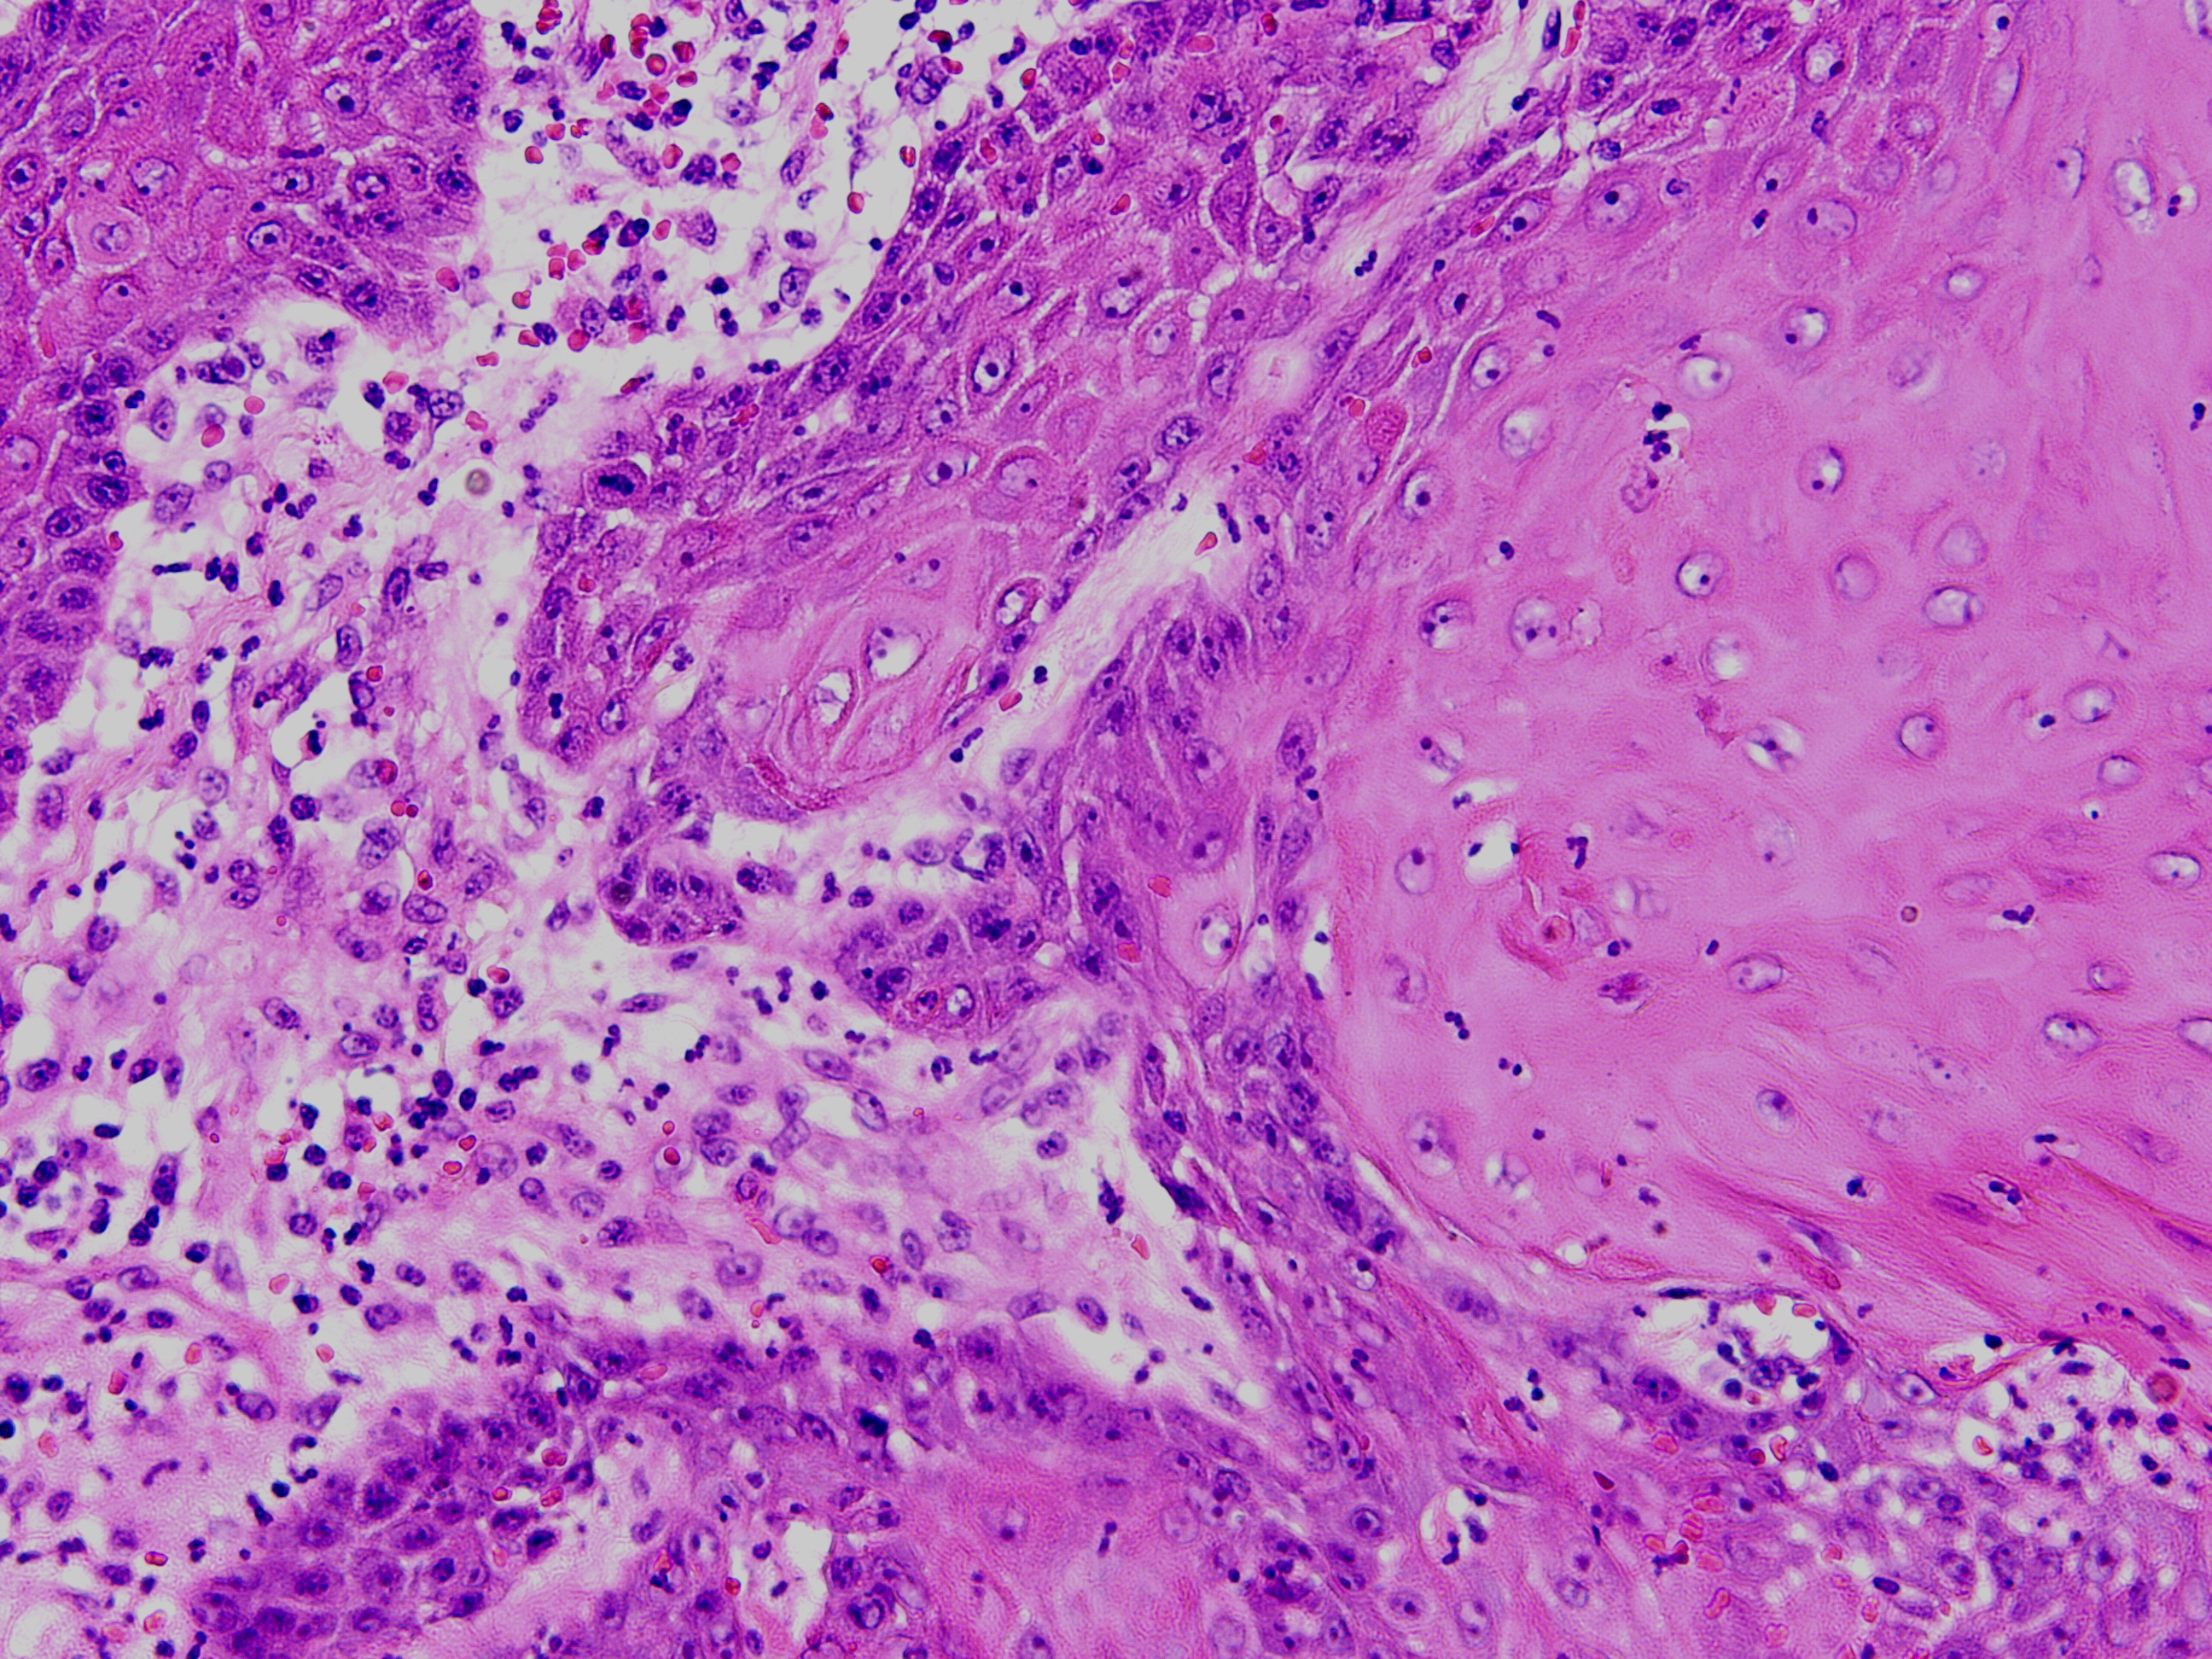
View 1: ×200.
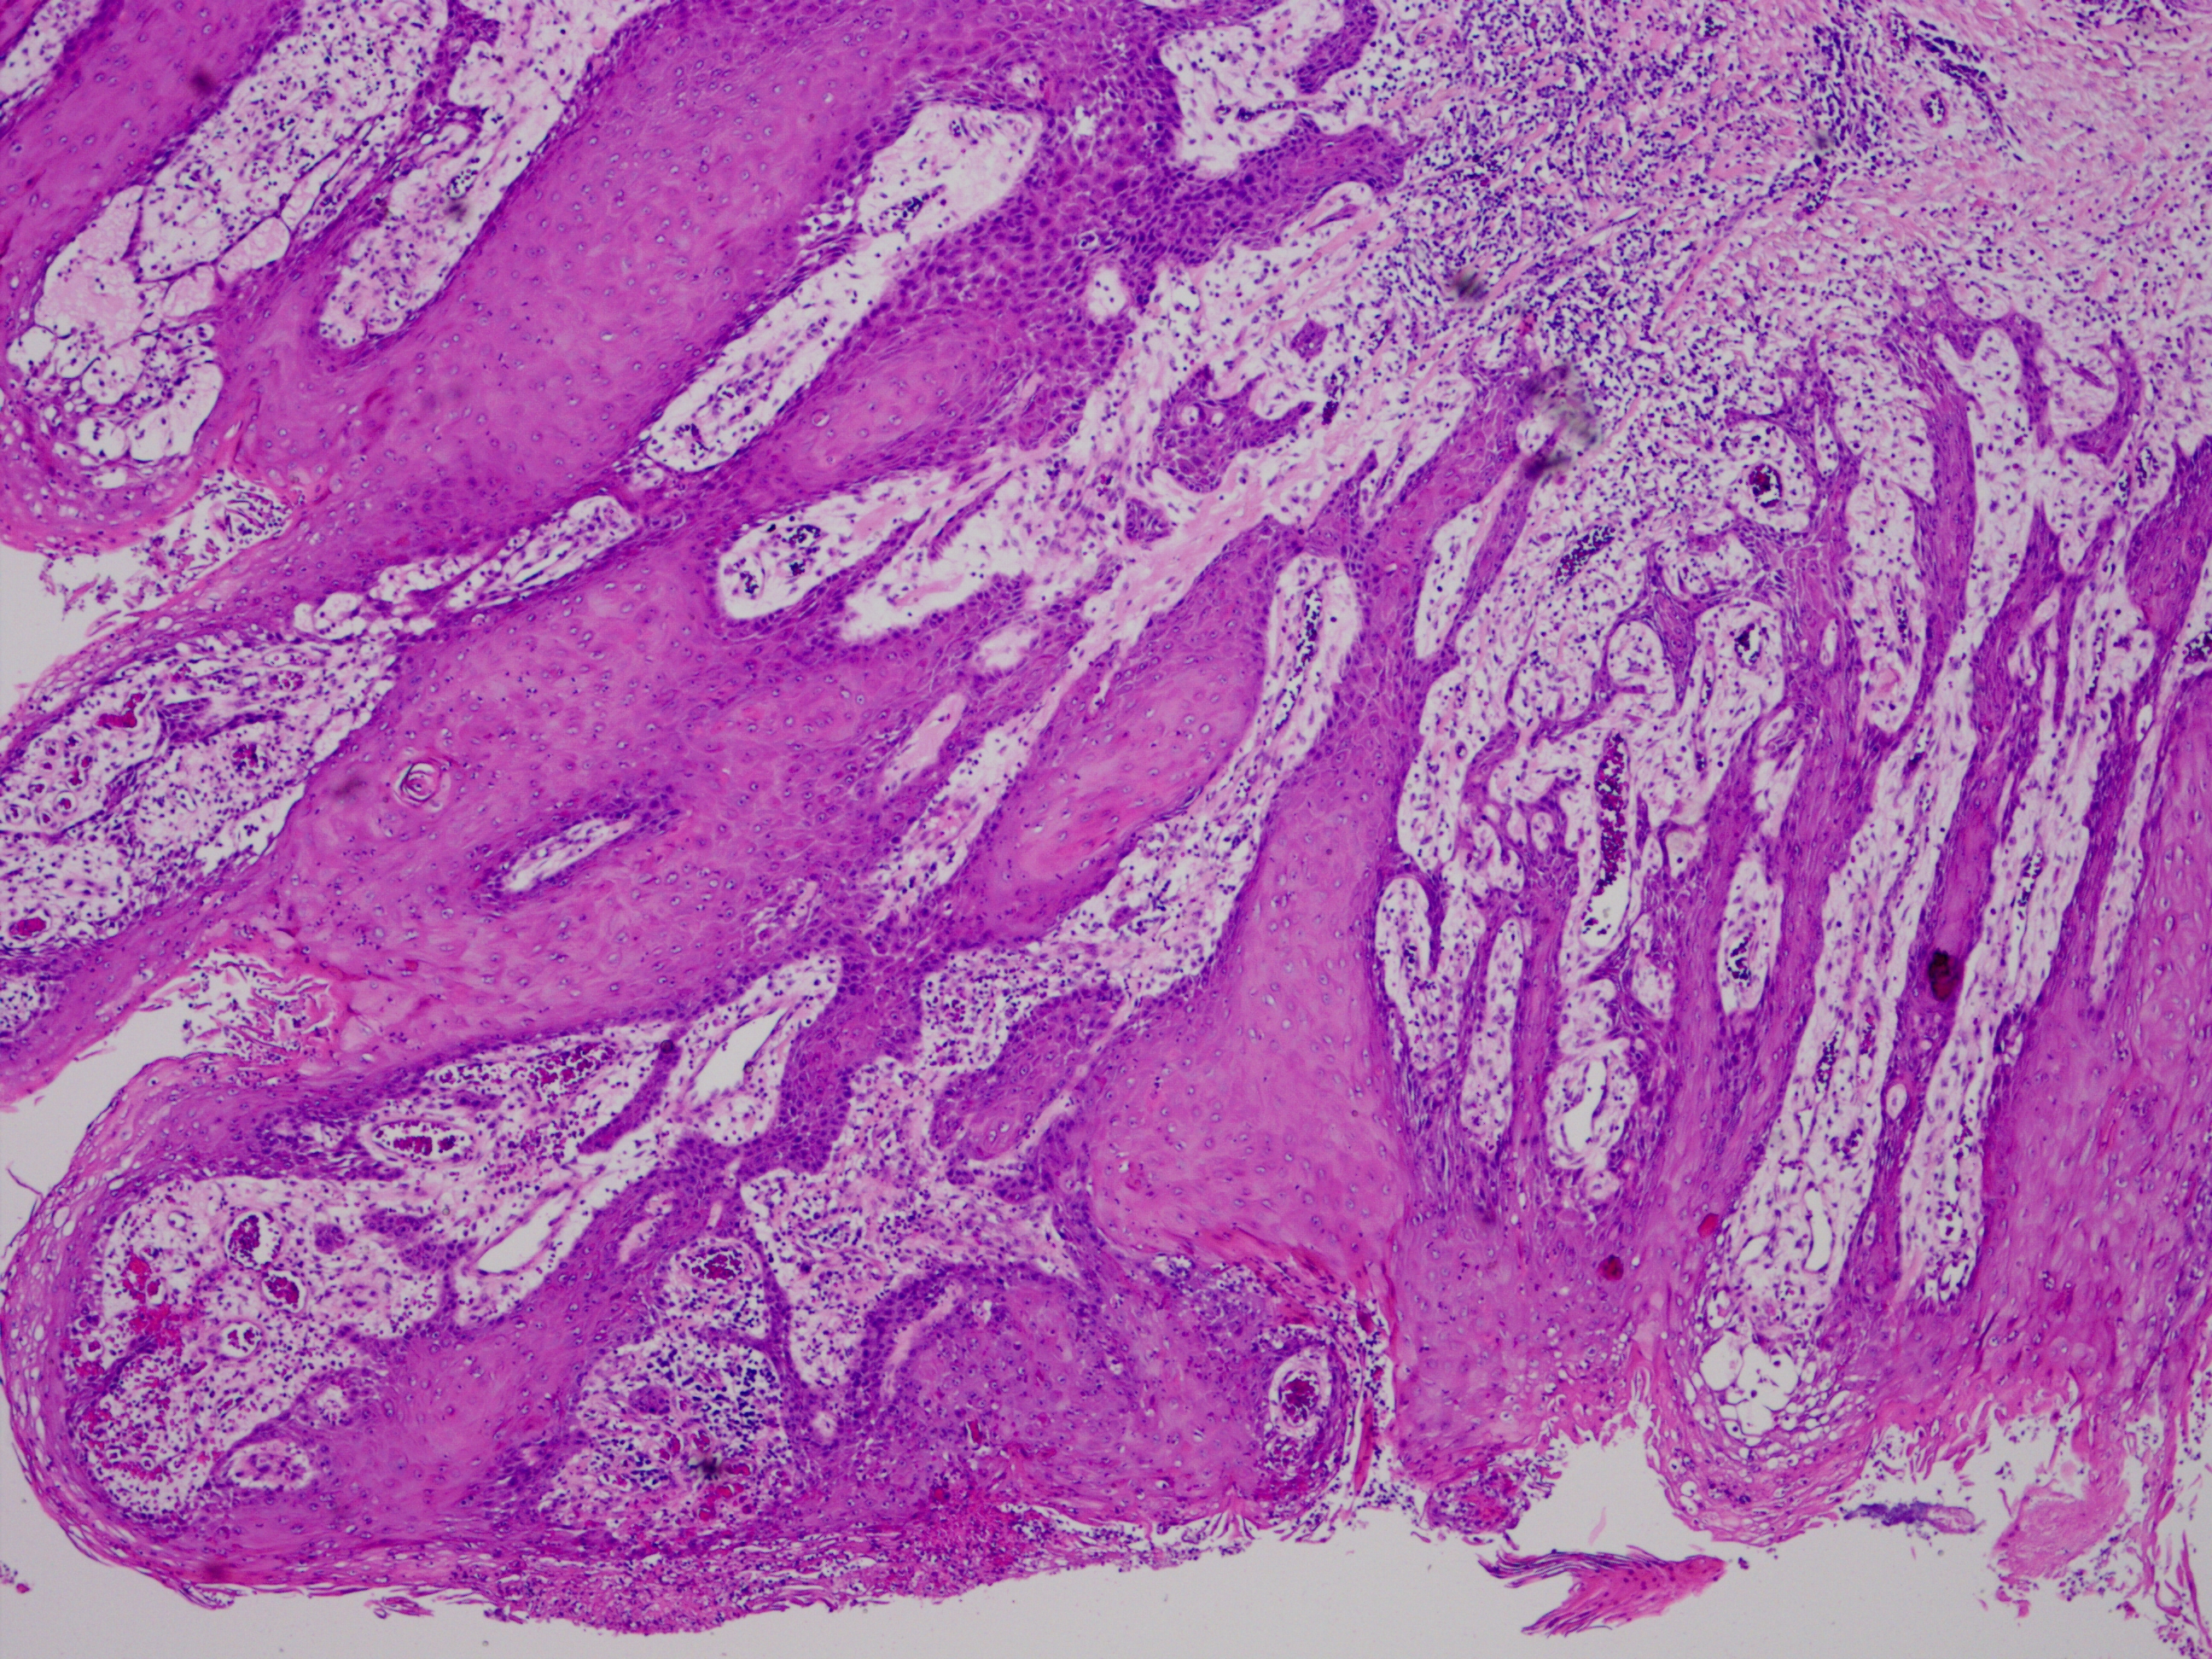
View 2: ×40.
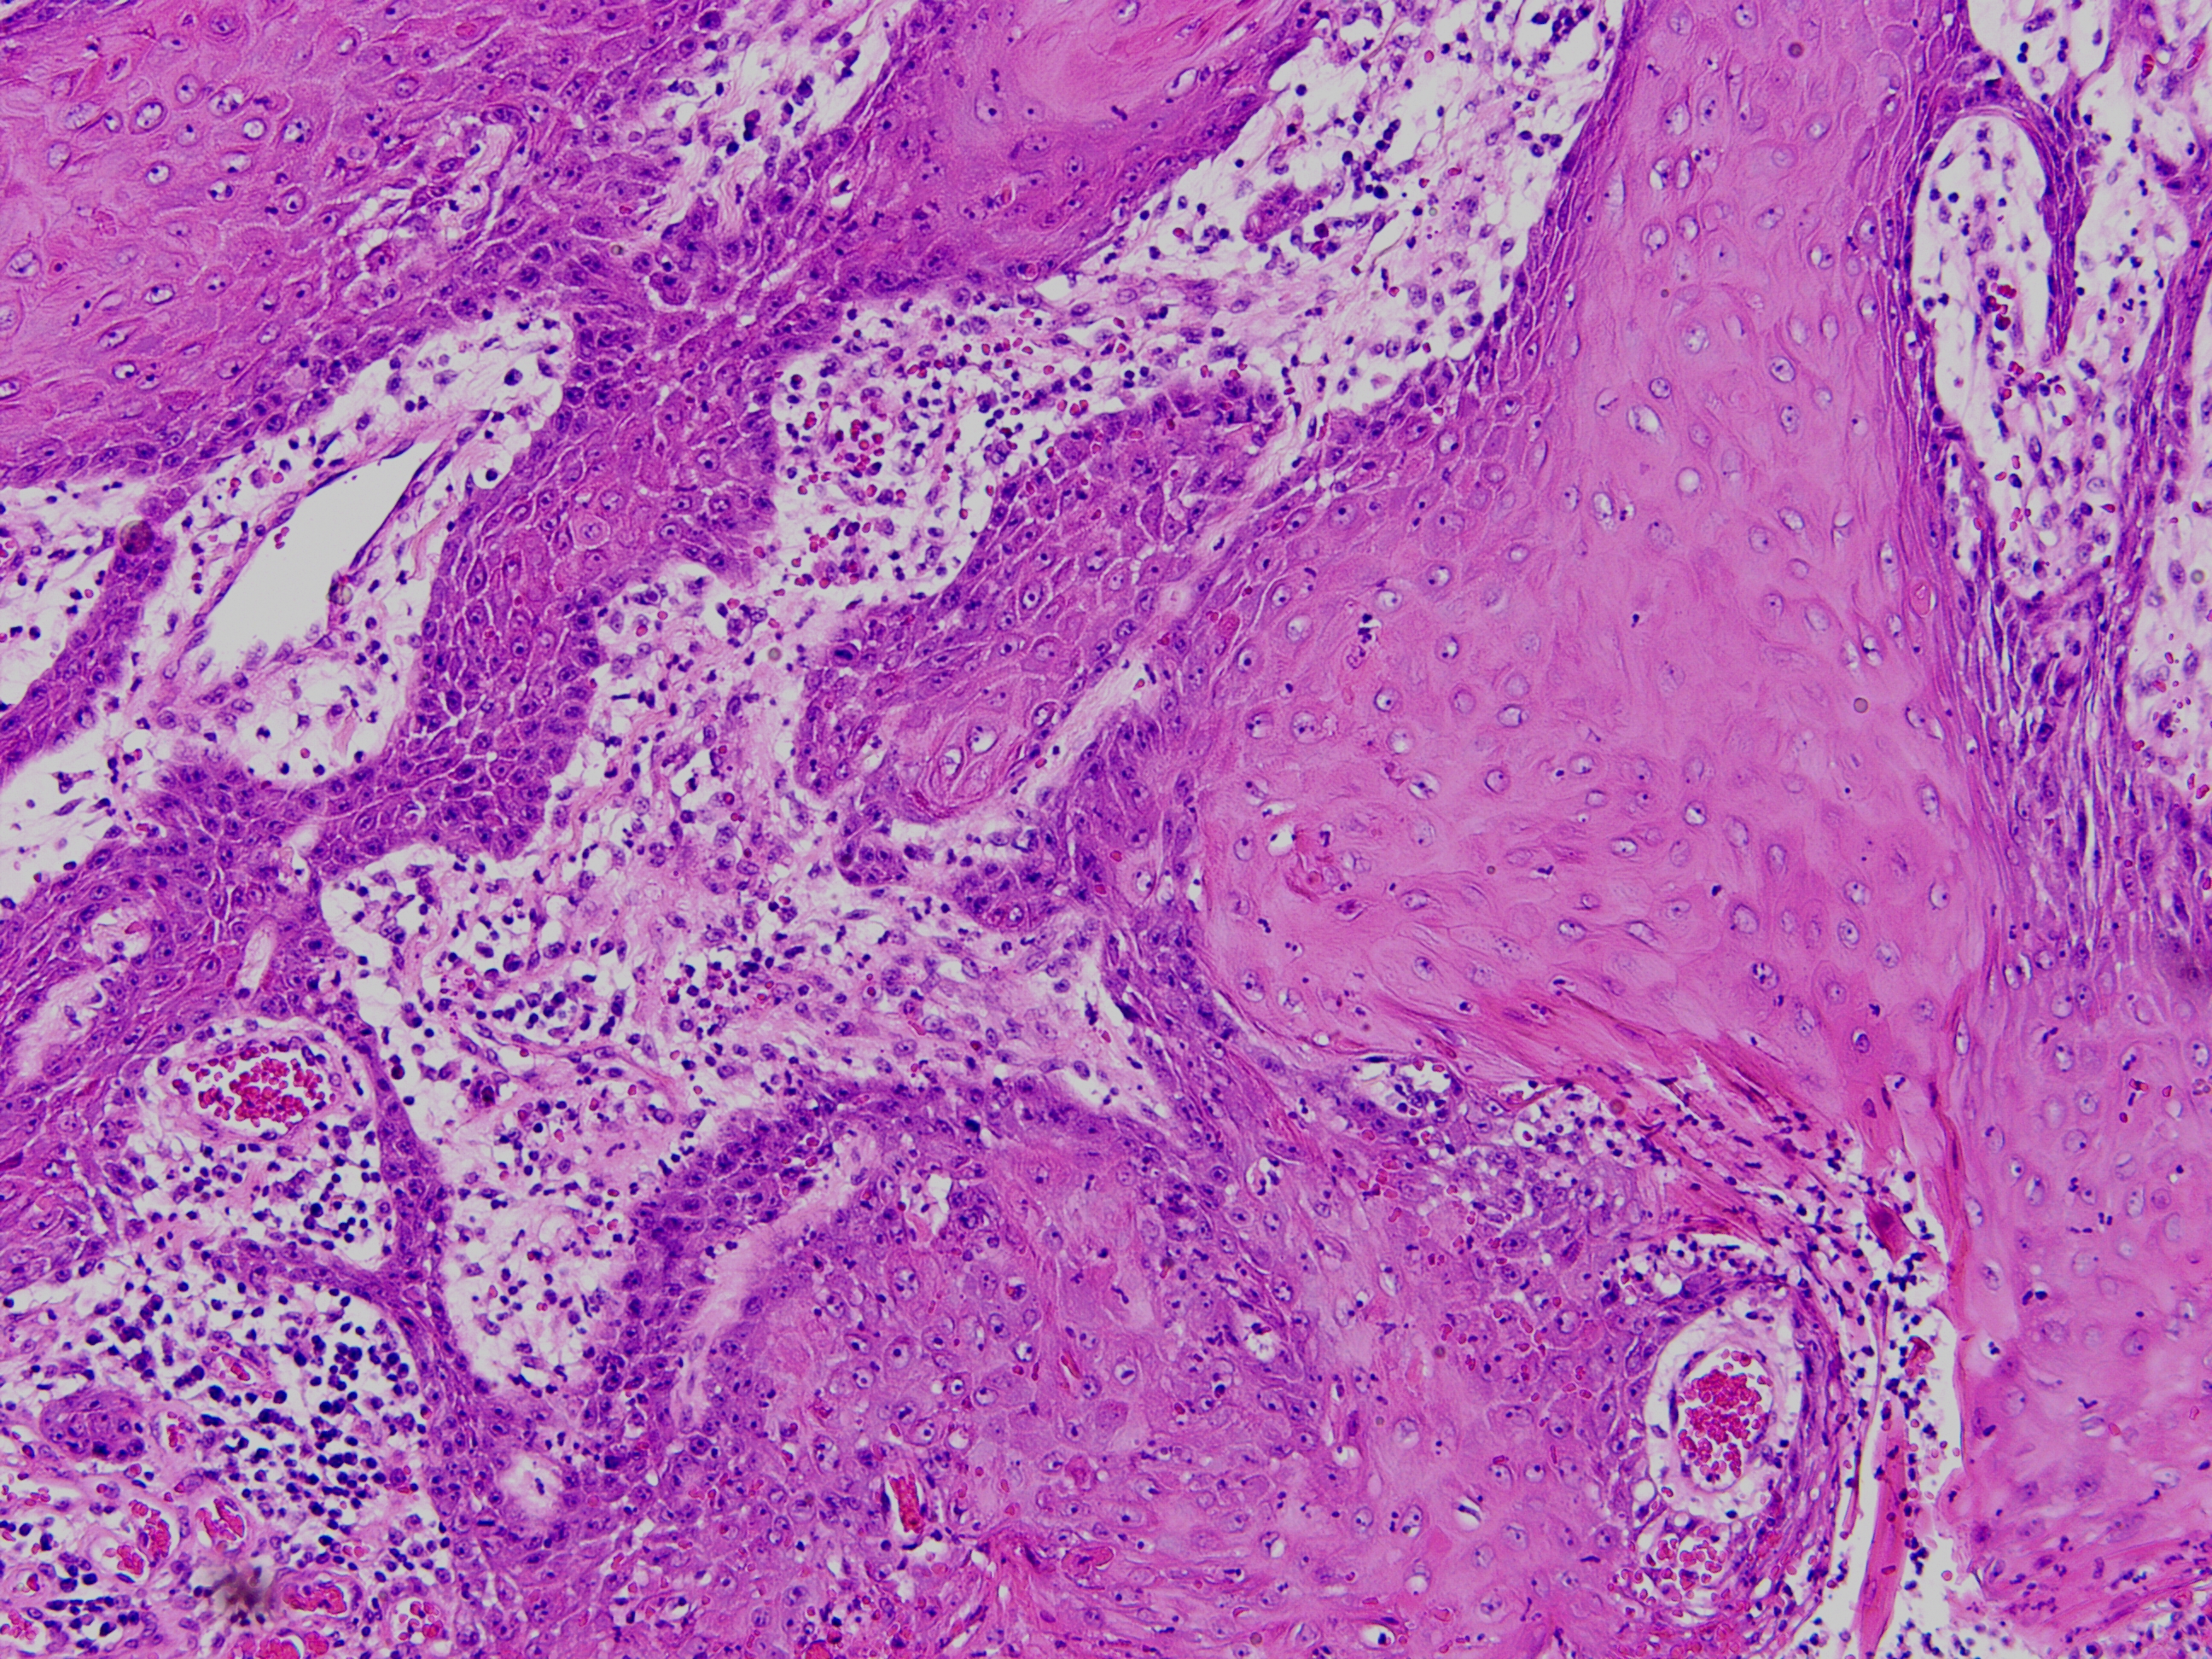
View 3: ×100.
H&E section from the buccal mucosa showing the lesion.
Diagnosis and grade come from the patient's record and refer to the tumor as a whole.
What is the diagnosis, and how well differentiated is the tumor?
Well differentiated oral squamous cell carcinoma.